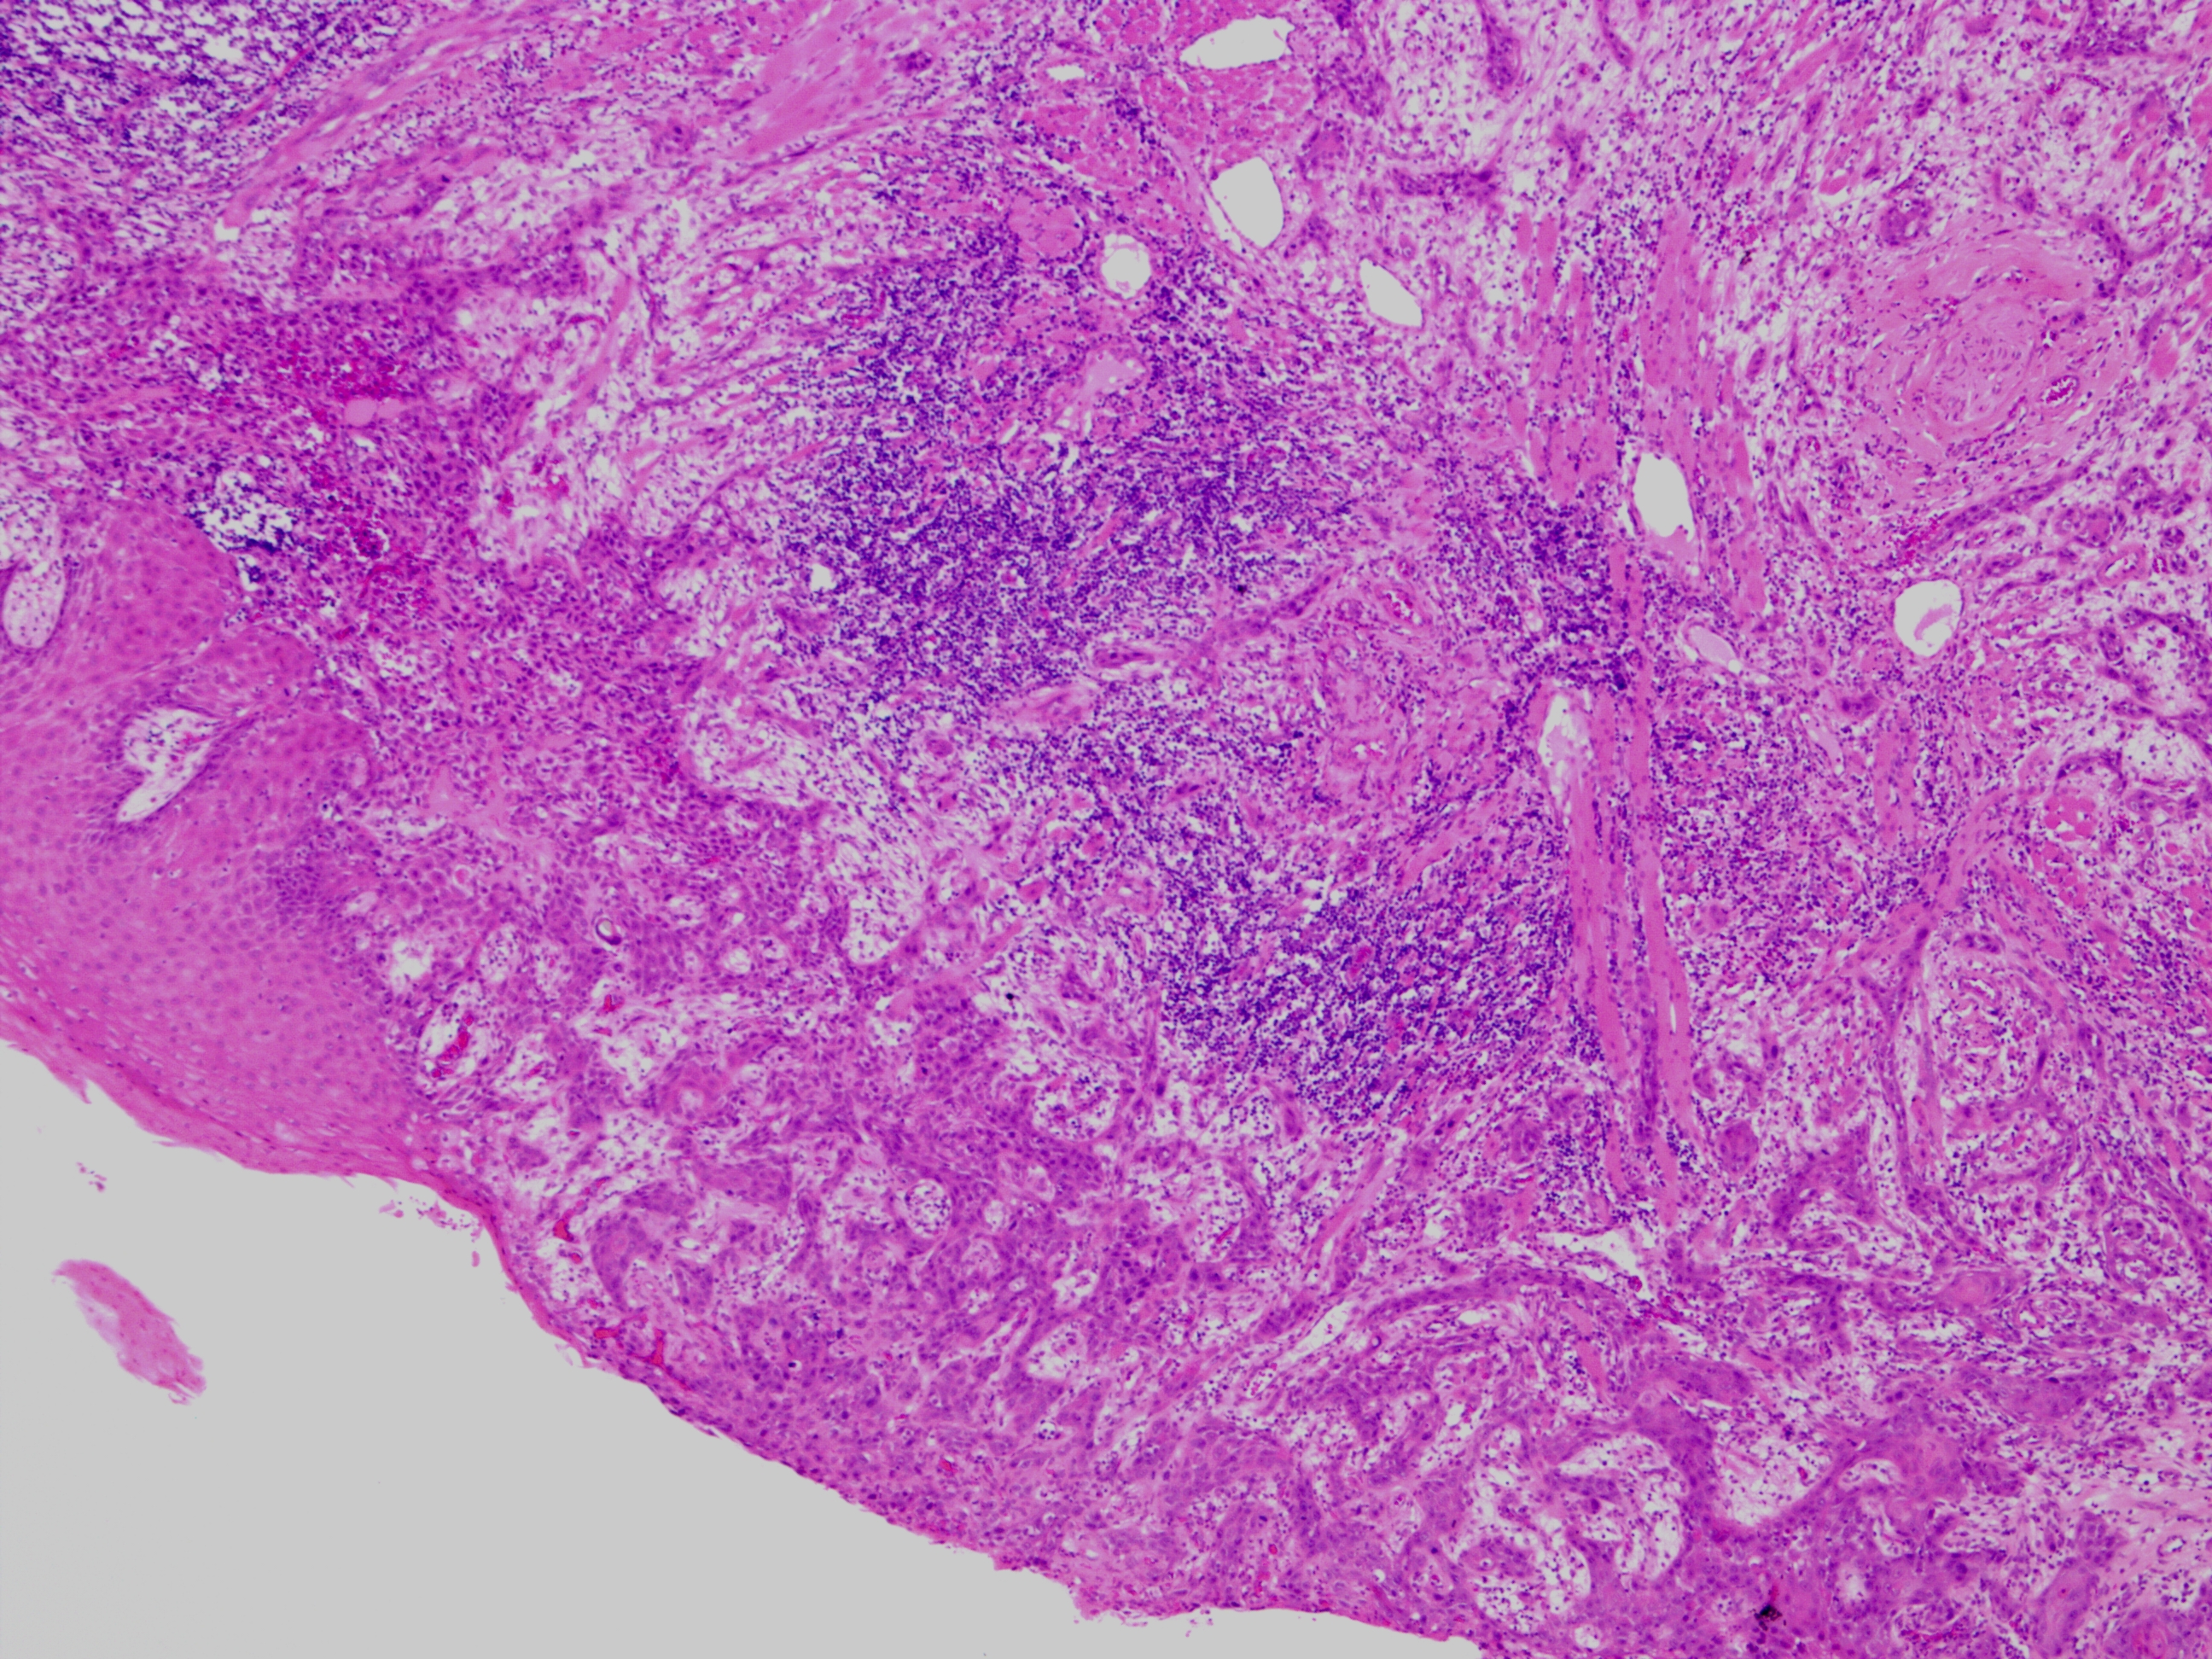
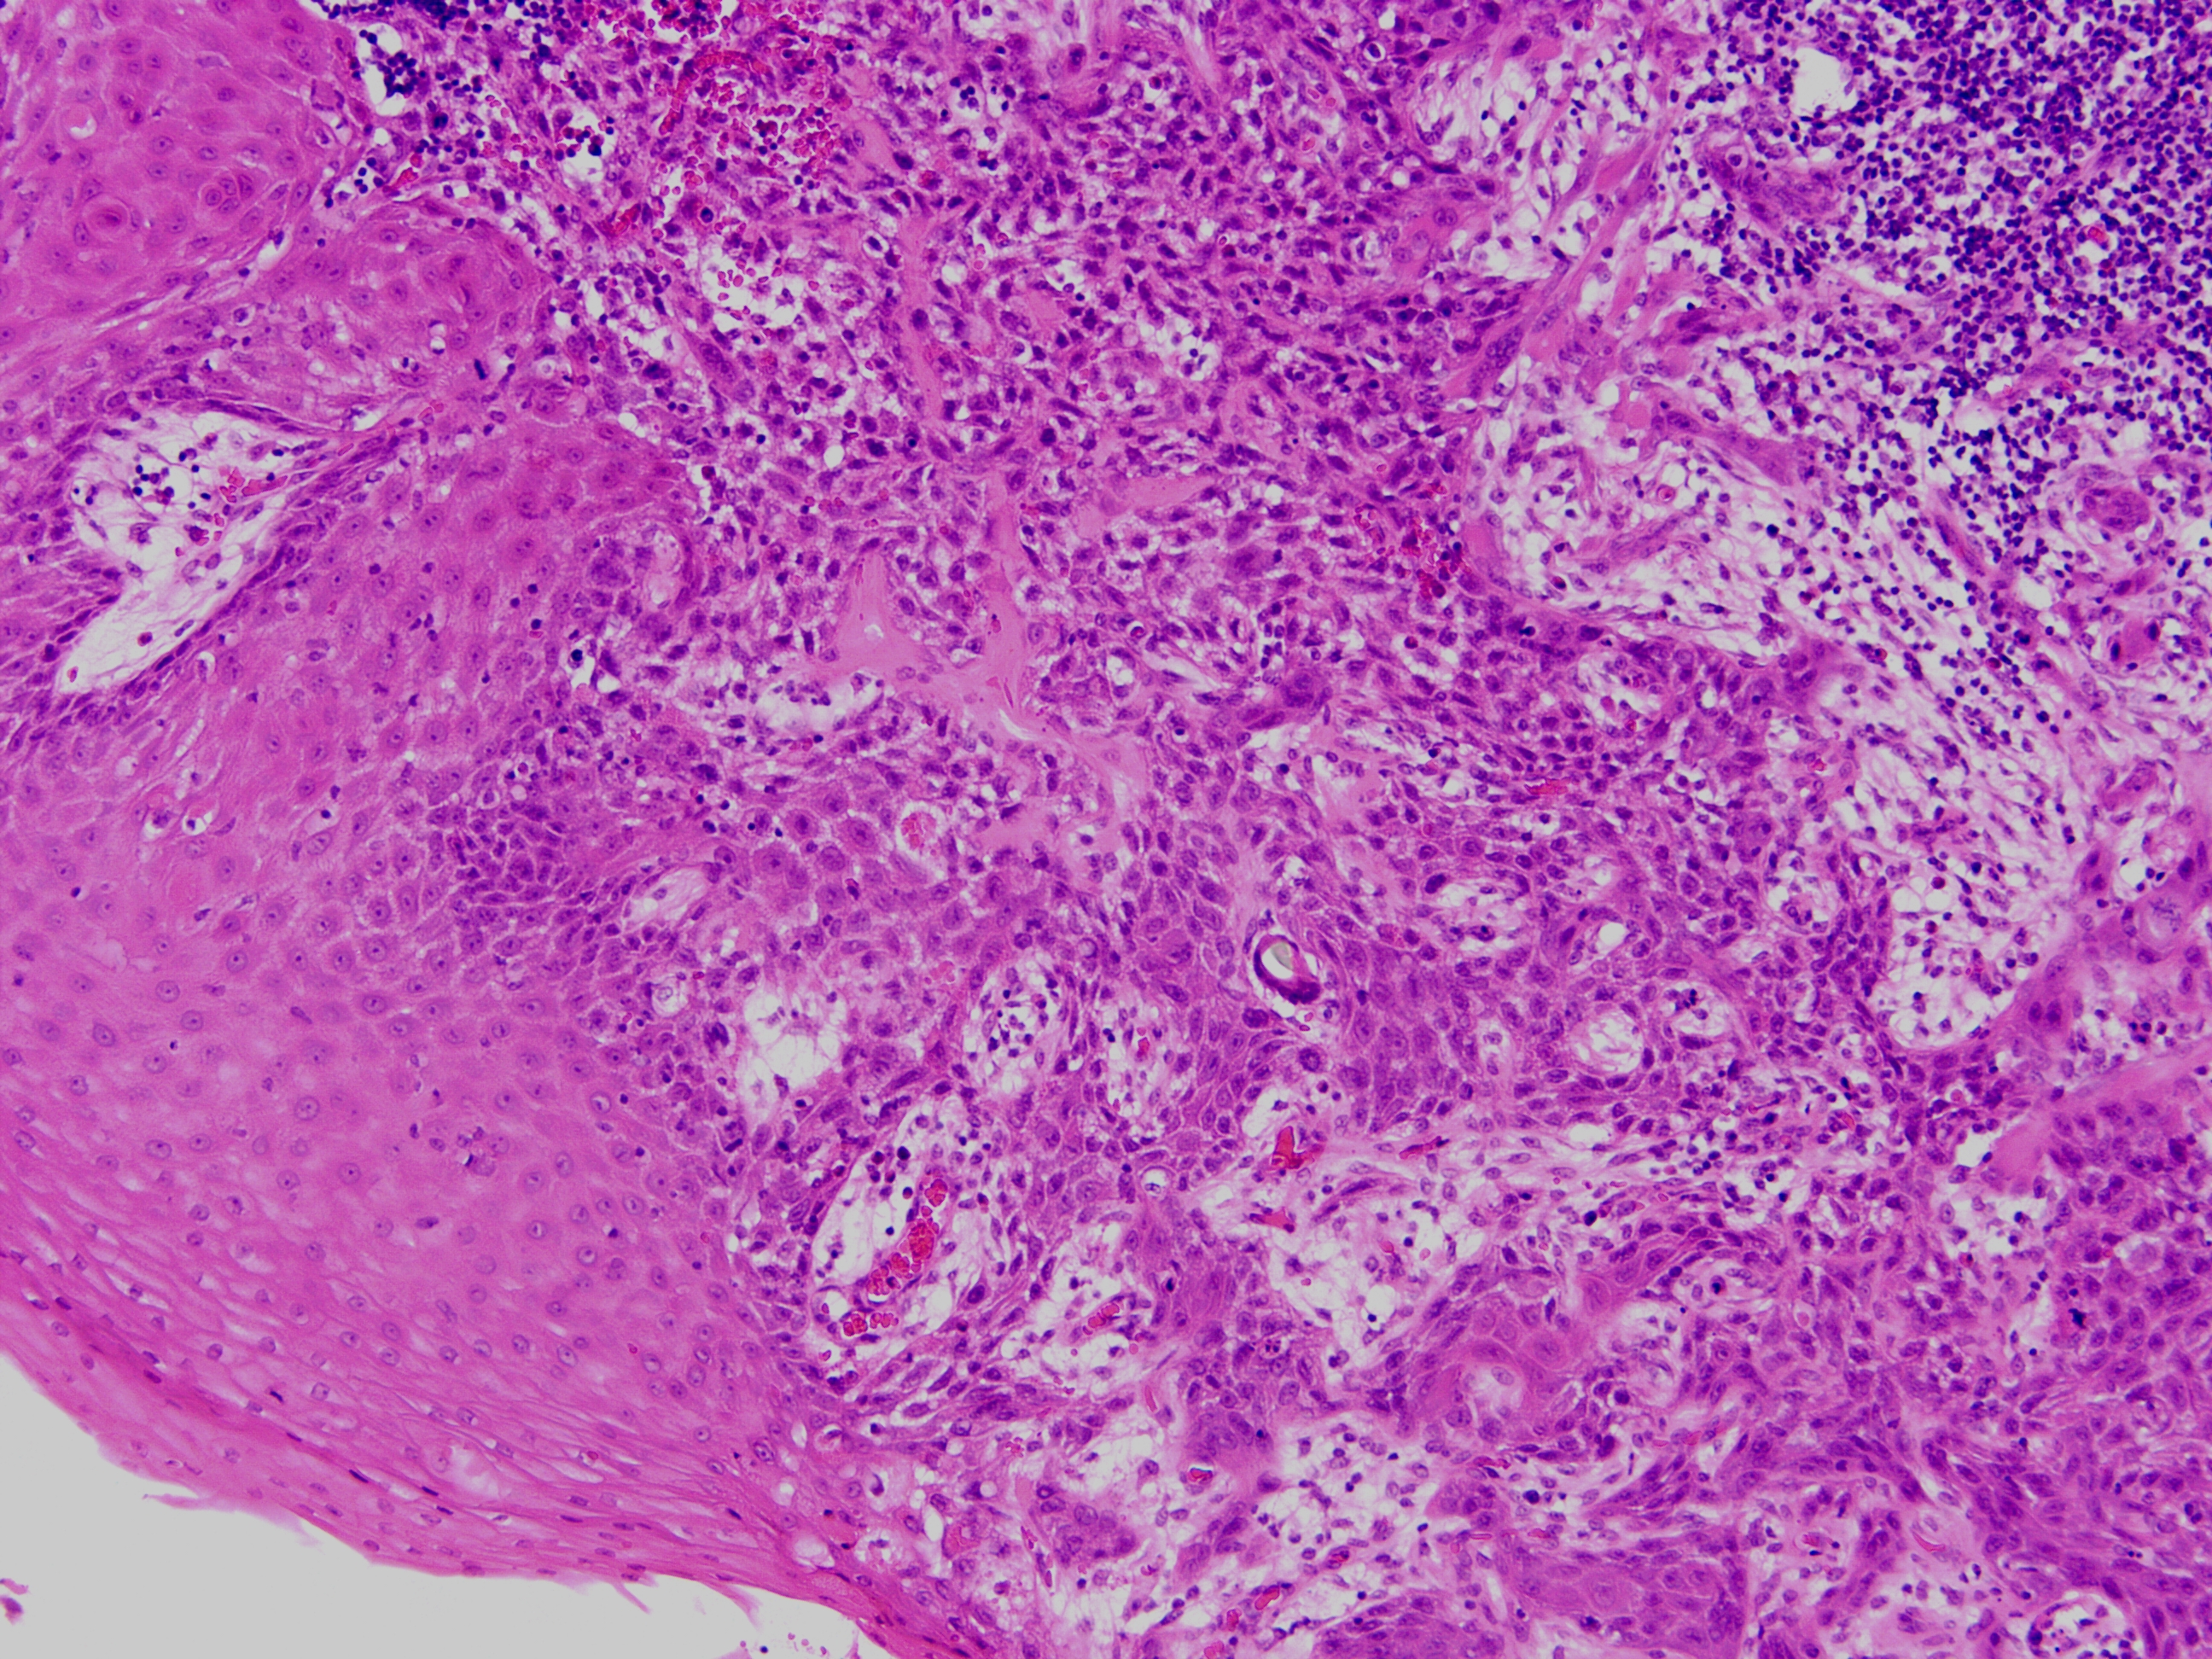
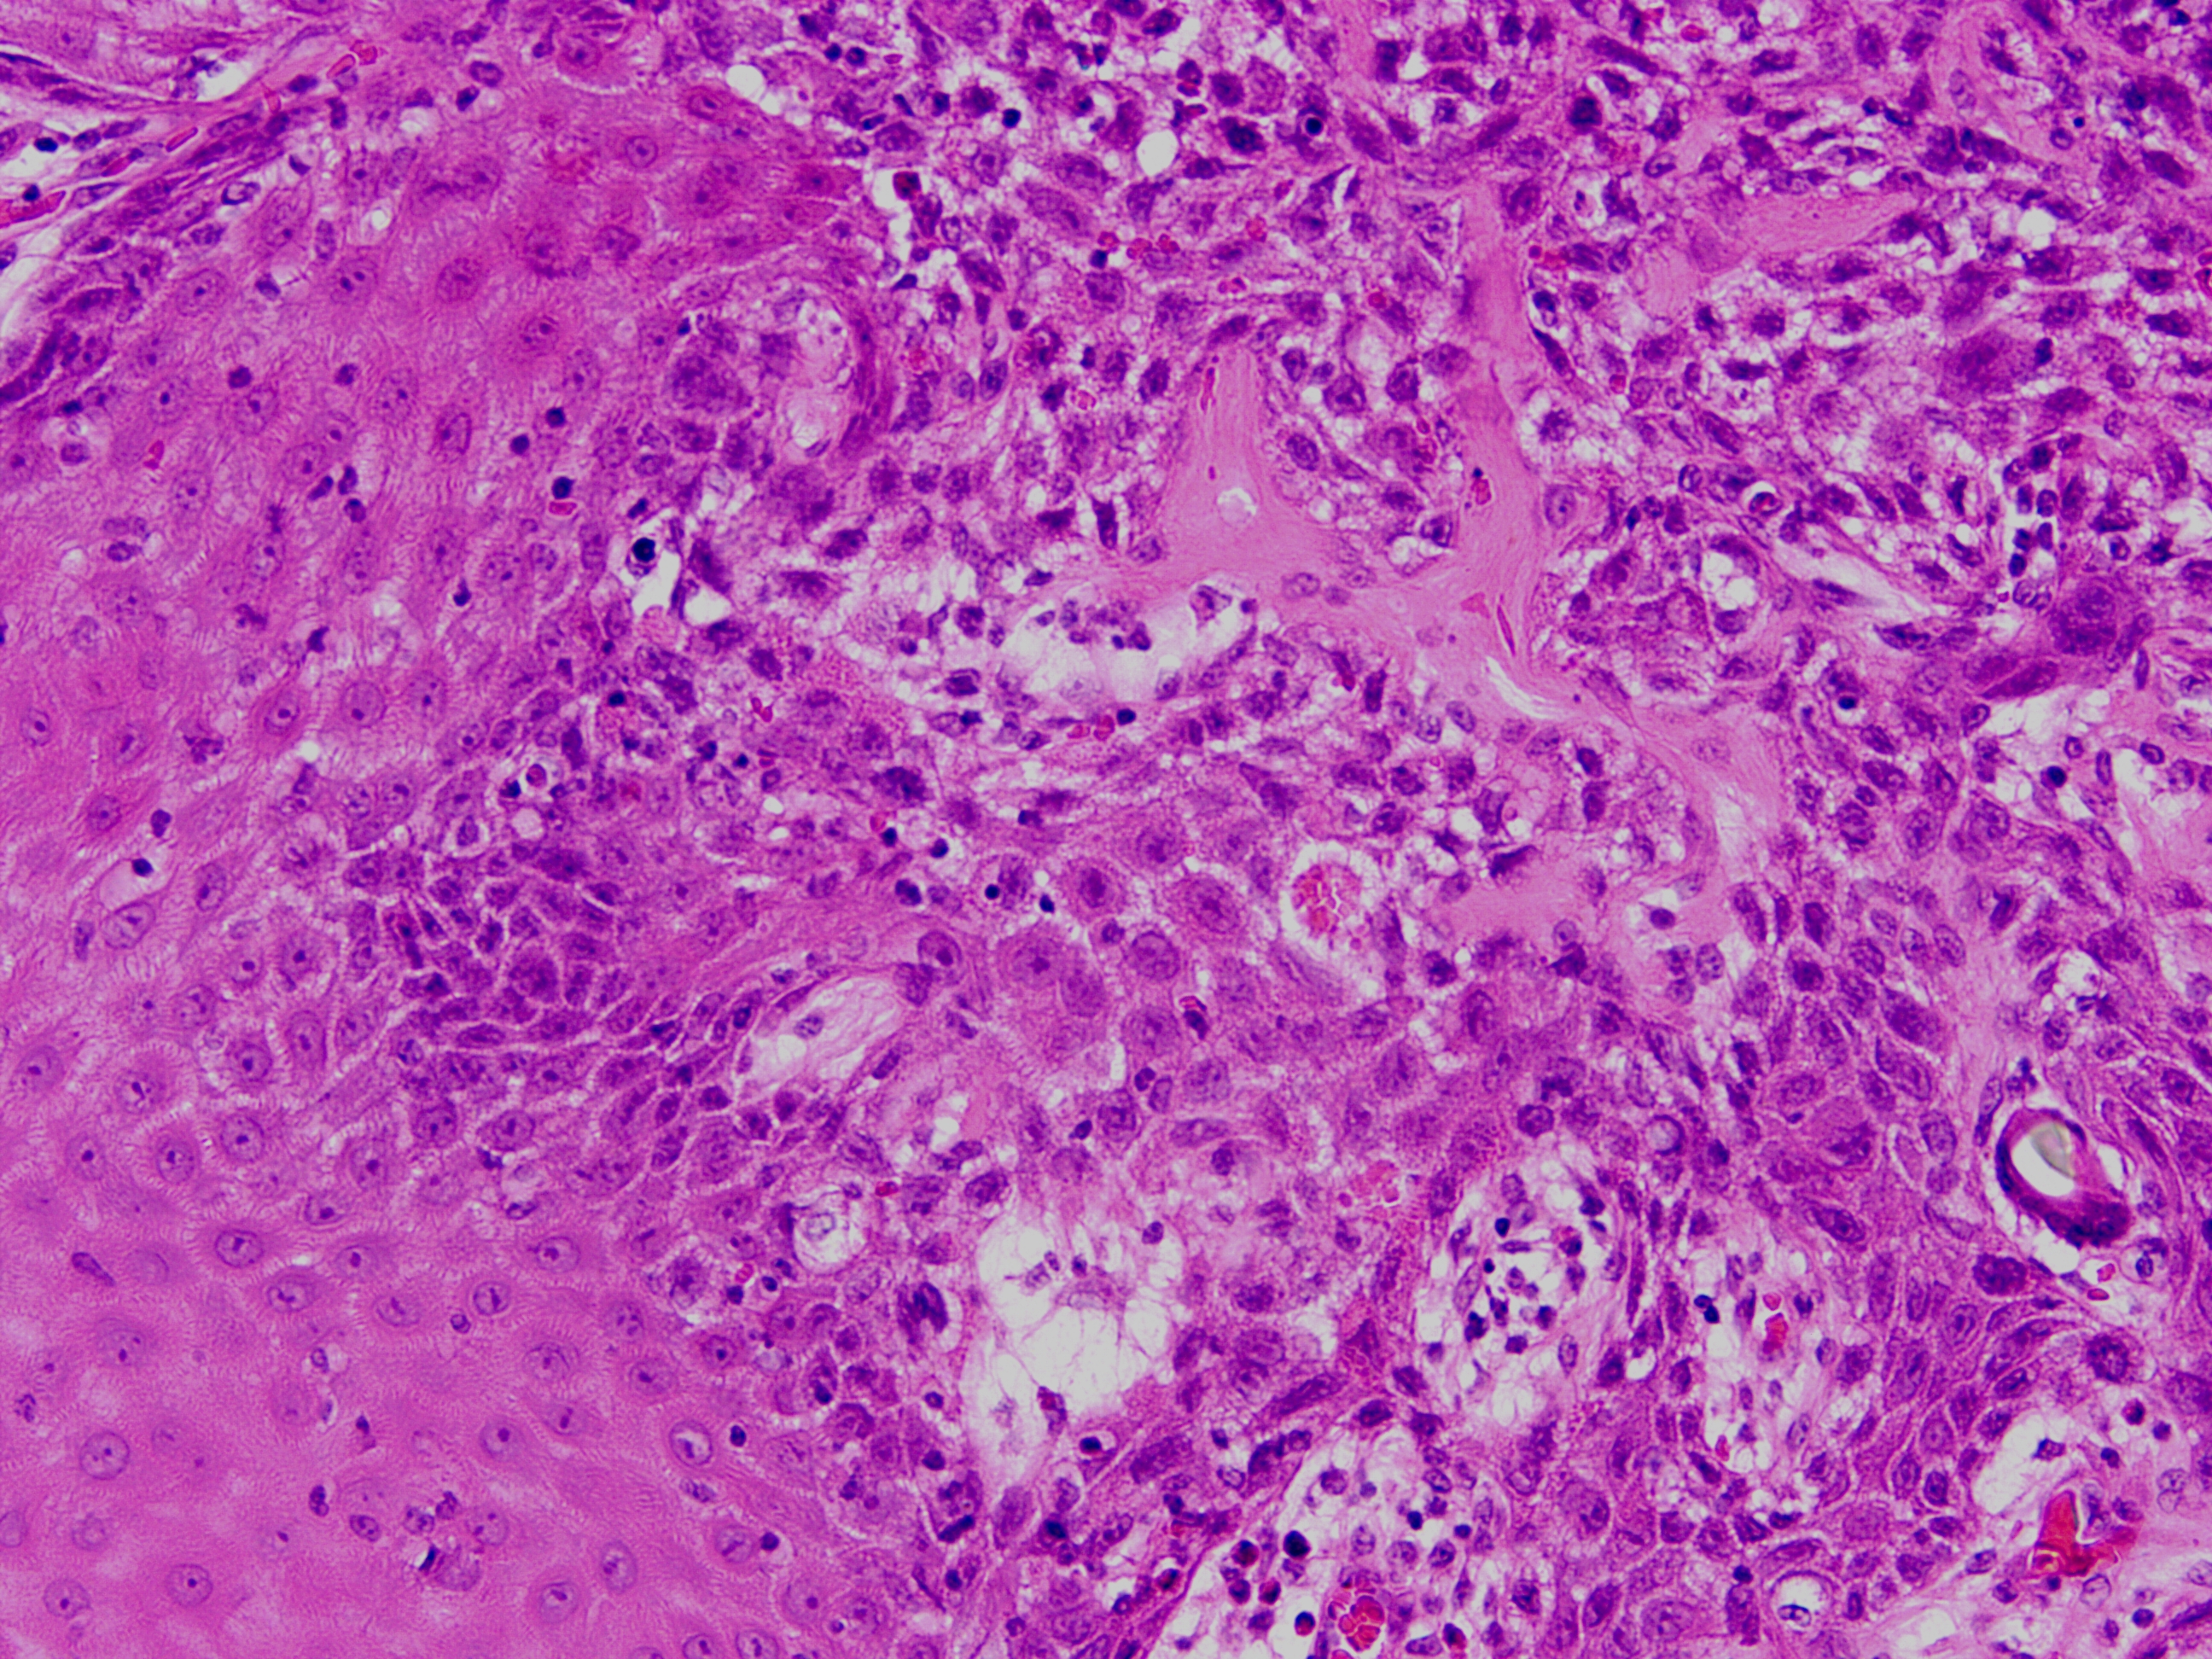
Light microscopy, hematoxylin and eosin stain, tissue from the tongue. In view is the lesion at ×40, ×100 and ×200, in that order.
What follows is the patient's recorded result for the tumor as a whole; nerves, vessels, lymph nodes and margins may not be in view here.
The patient's tumor was reported as squamous cell carcinoma, poorly differentiated. The record notes perineural invasion. The record does not list vascular invasion or lymph node metastasis. The resection margin was recorded as clear of tumor.